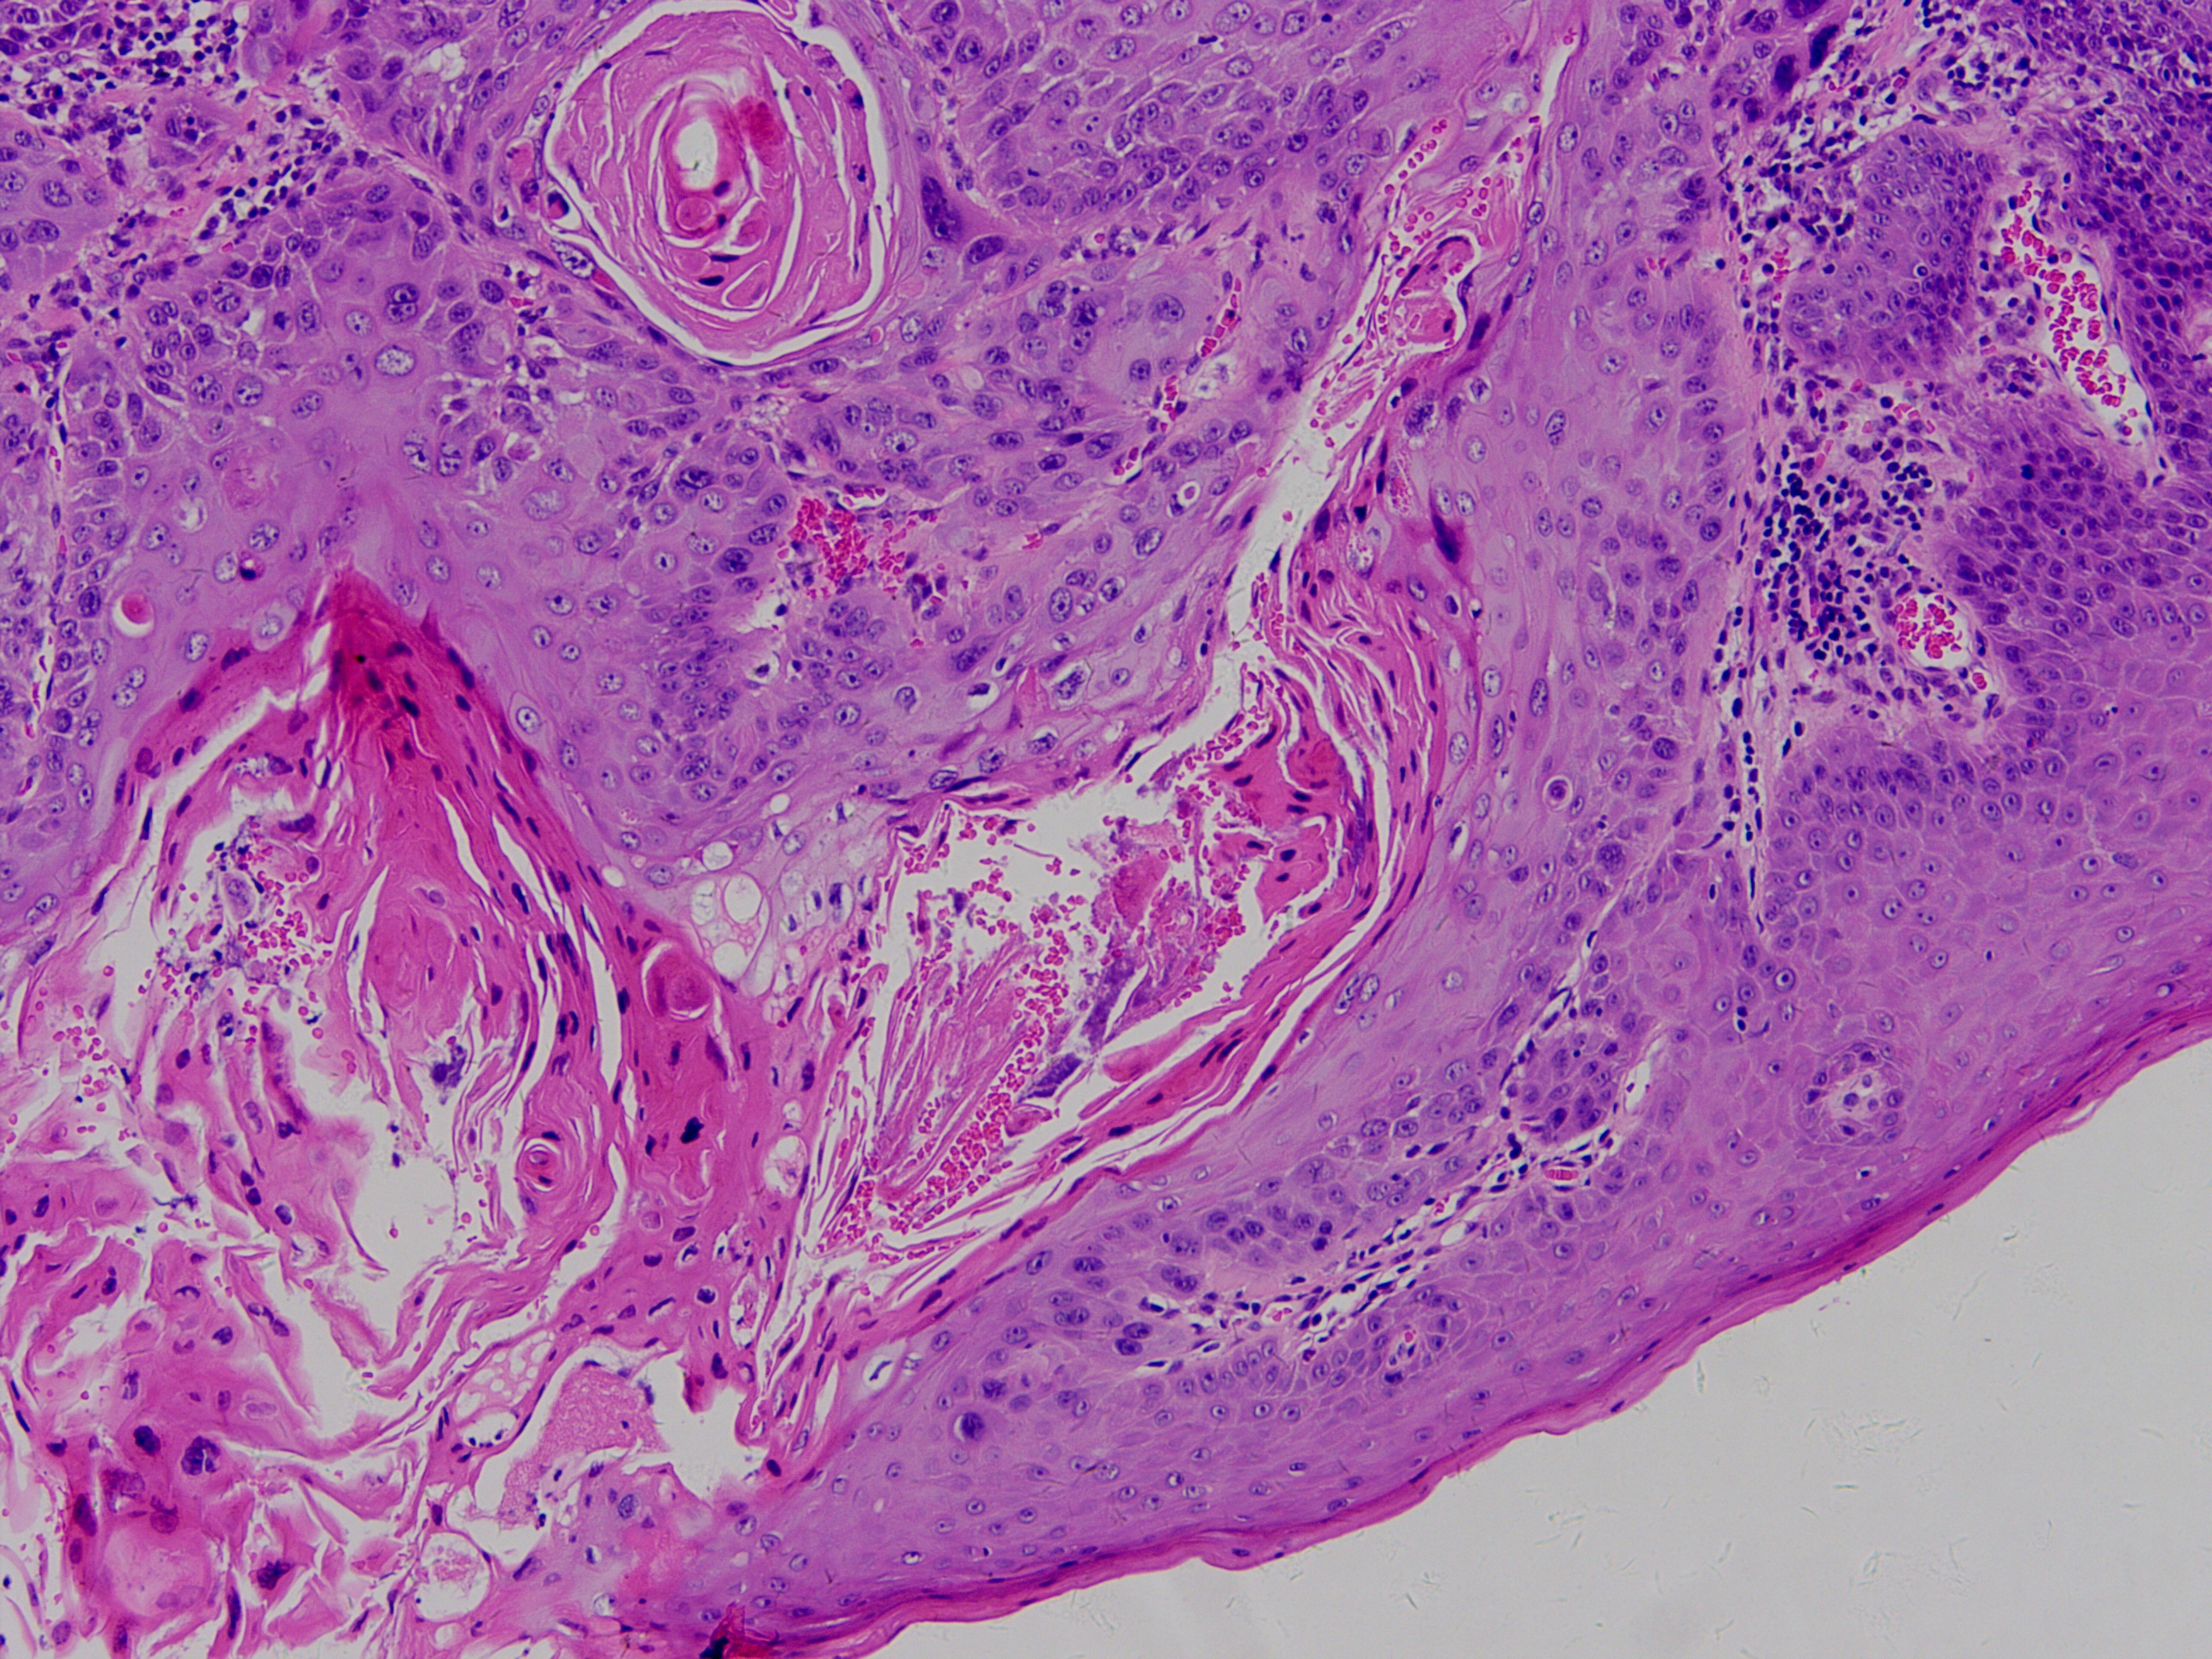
Image 1: H&E stain, ×100.
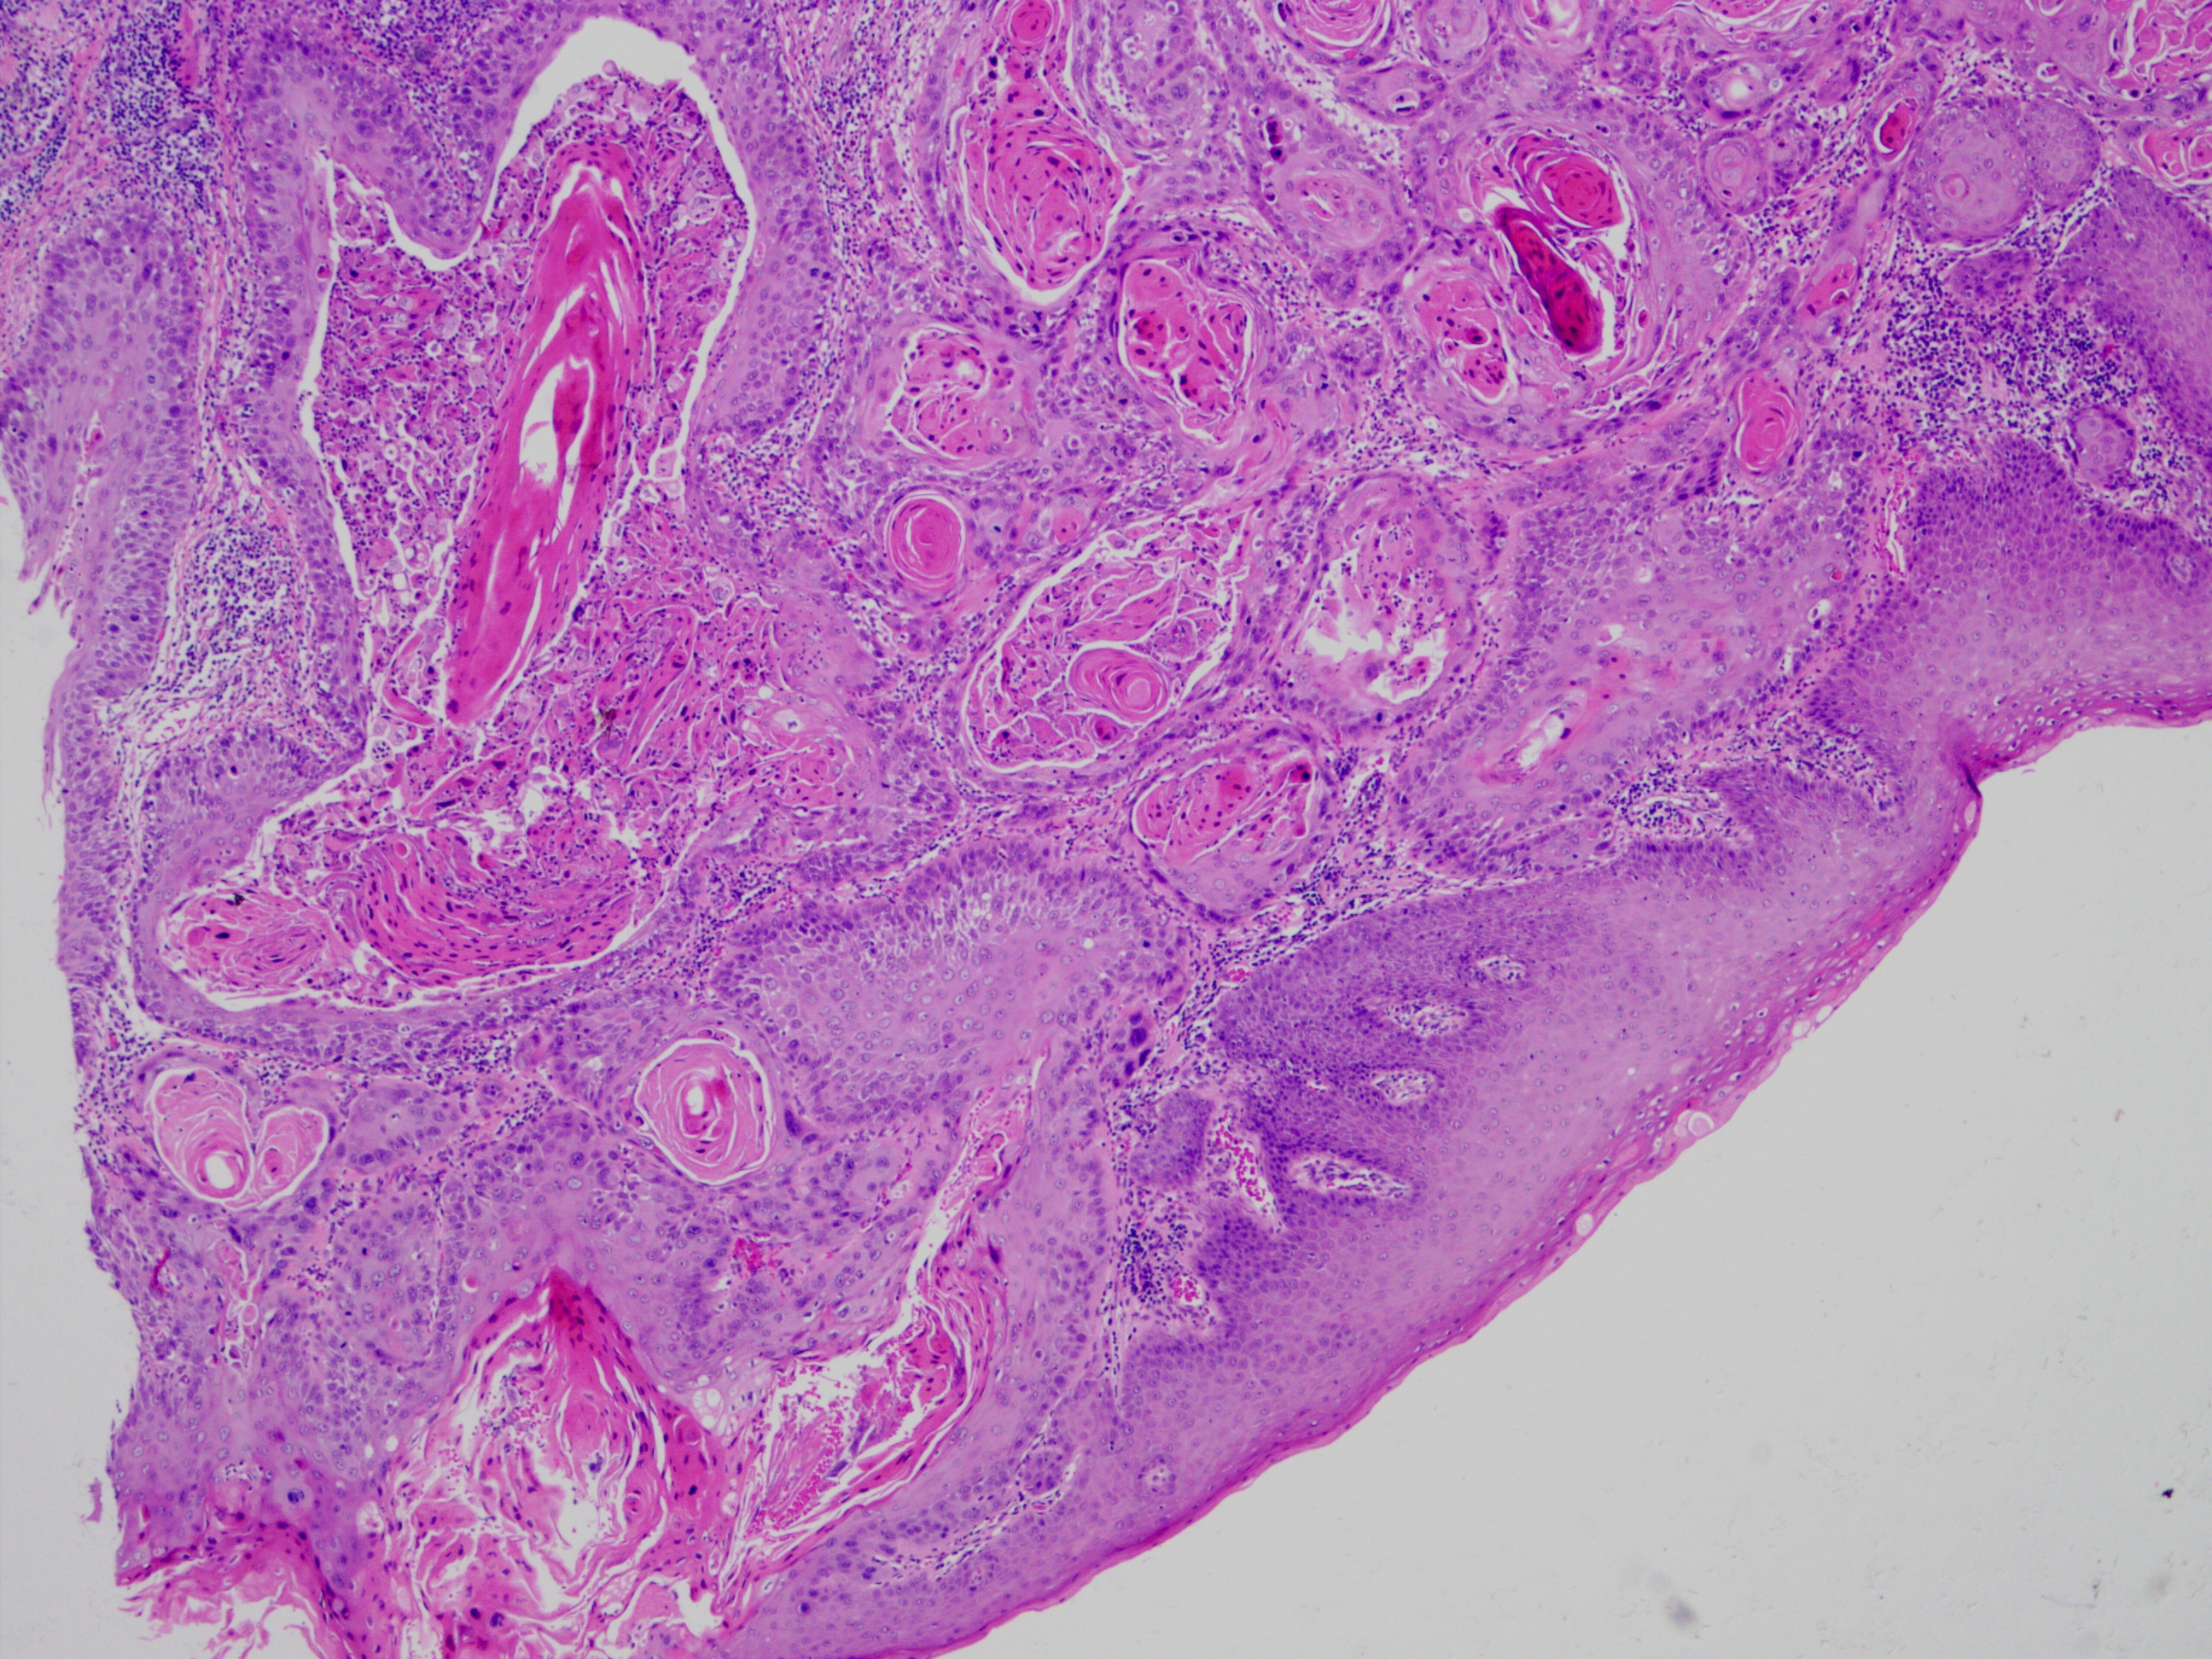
Image 2: H&E stain, ×40.
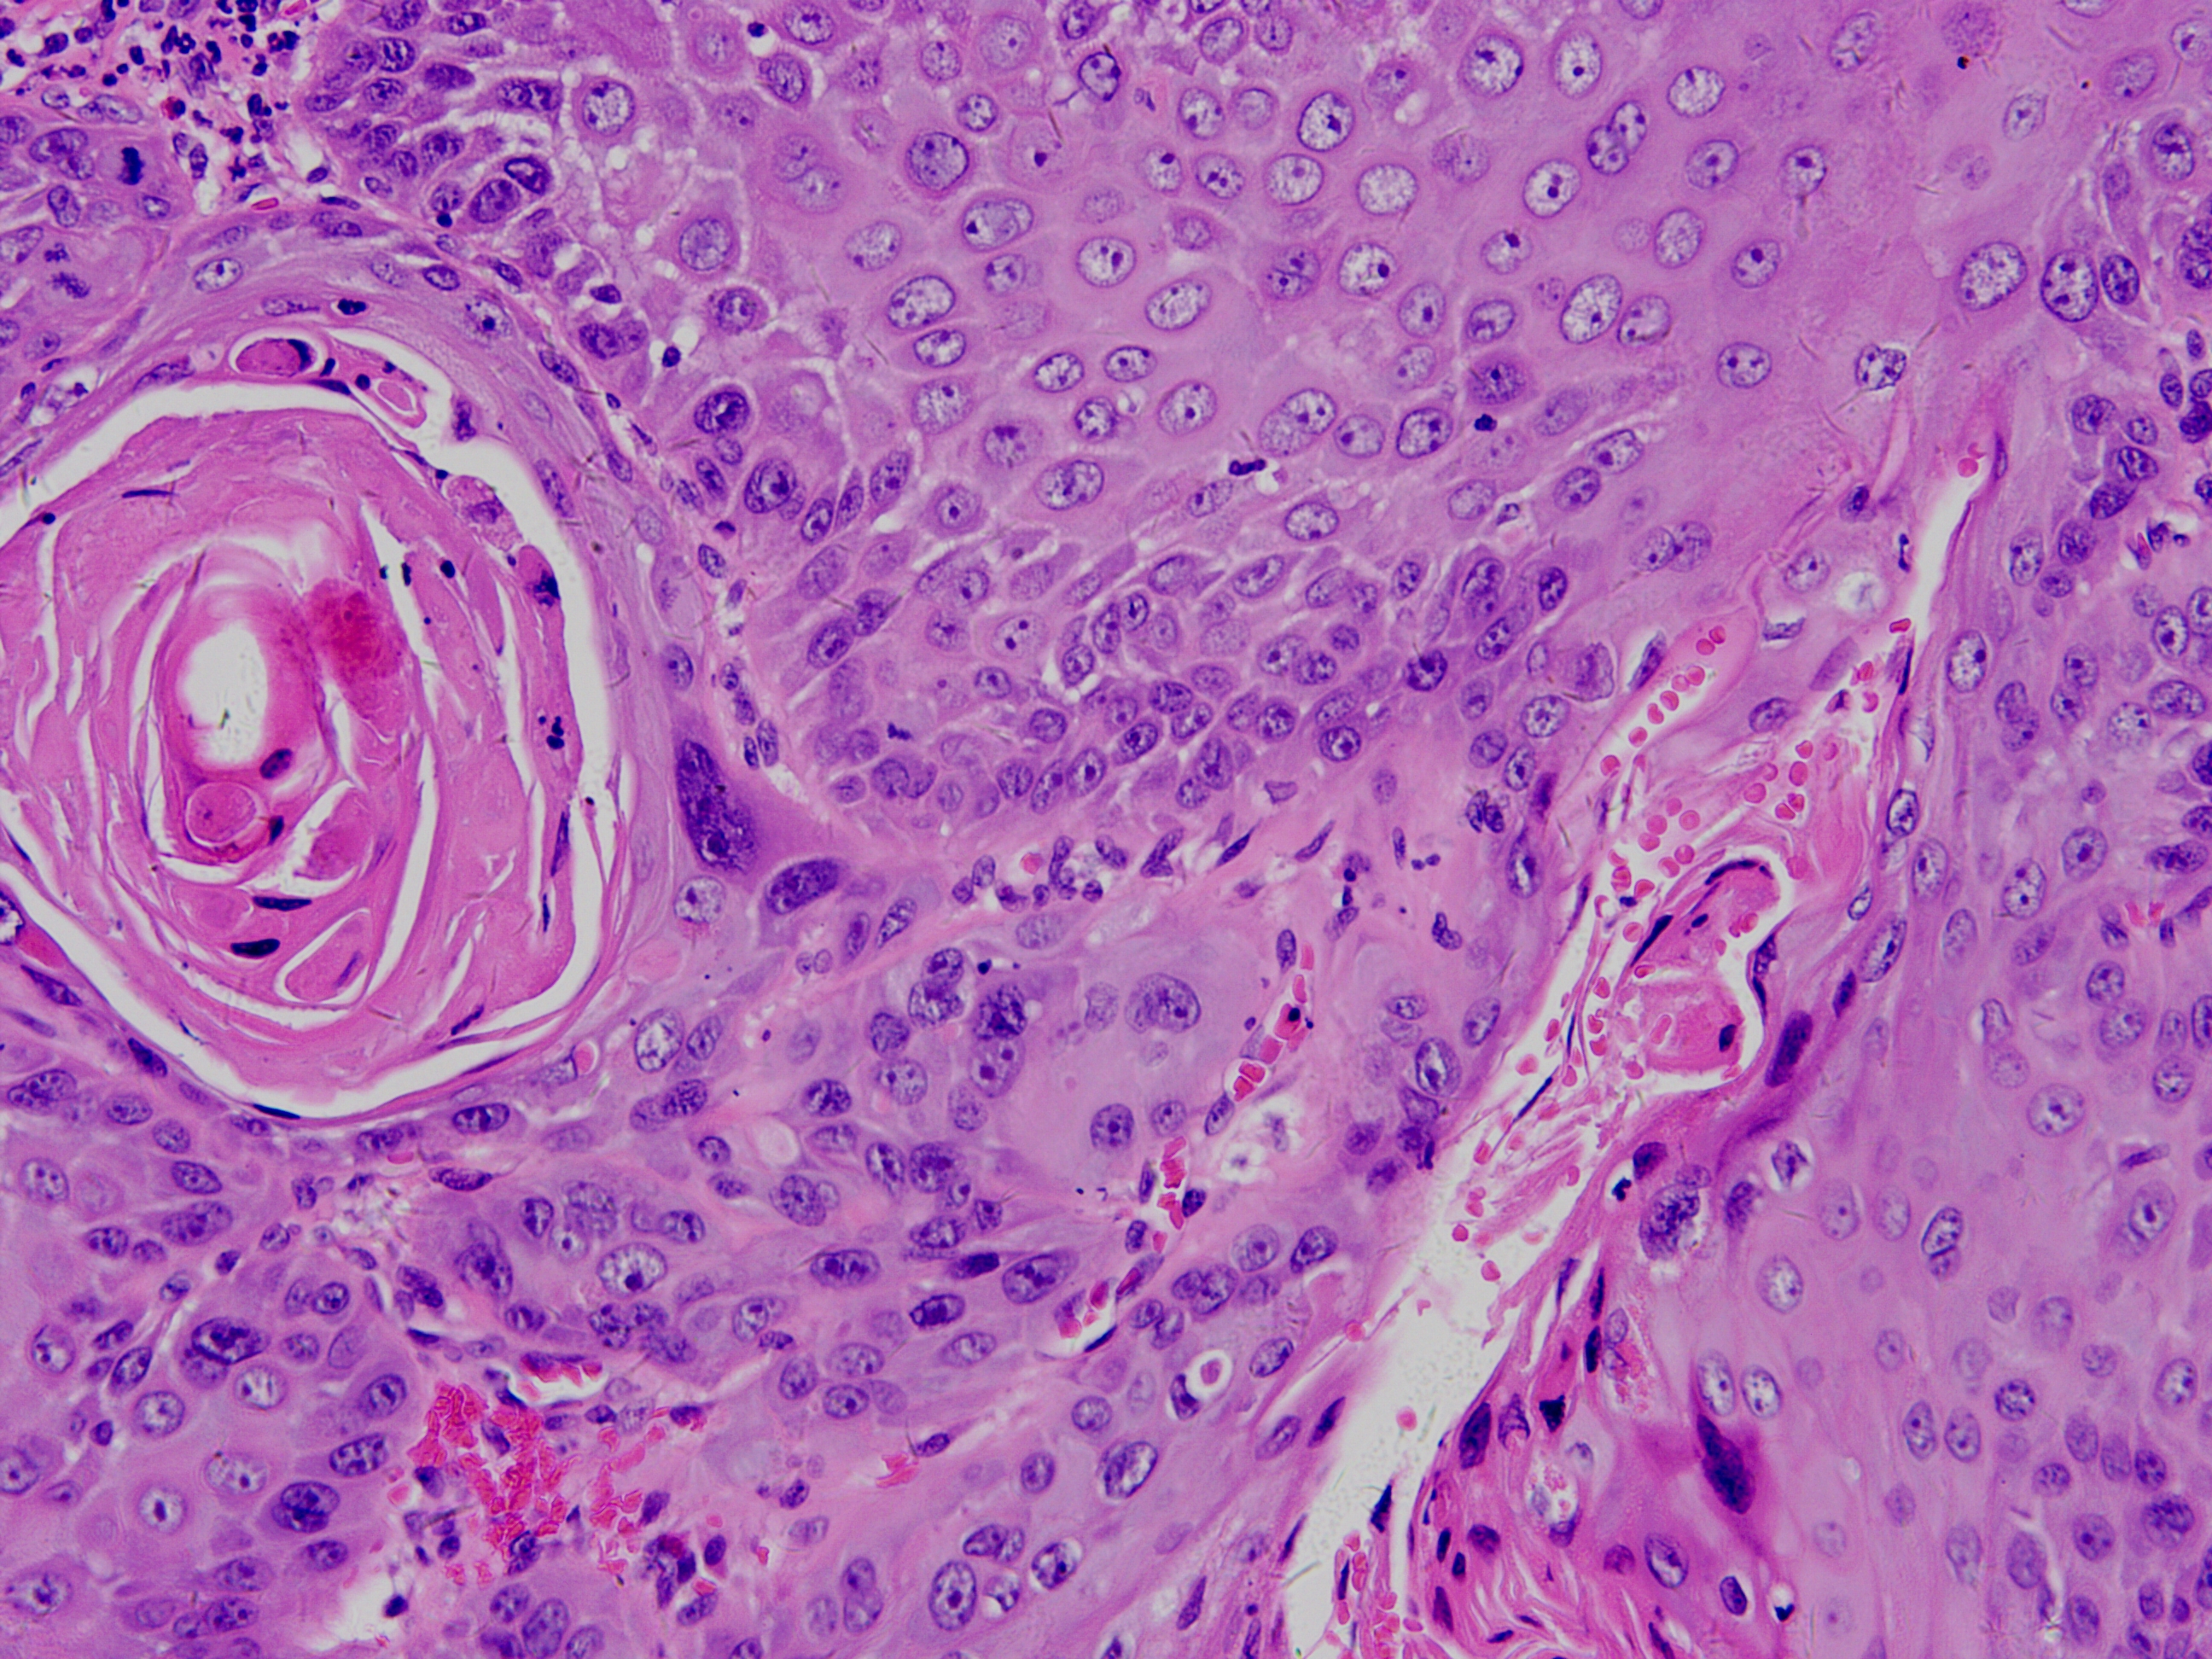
Image 3: H&E stain, ×200.
H&E-stained tissue from a patient who had surgery for a lesion of the tongue. The photos show the tumor.
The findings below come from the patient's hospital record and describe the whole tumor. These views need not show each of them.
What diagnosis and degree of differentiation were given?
Squamous cell carcinoma (SCC), moderately differentiated.
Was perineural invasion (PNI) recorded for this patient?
No, none was recorded.
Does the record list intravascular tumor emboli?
No.
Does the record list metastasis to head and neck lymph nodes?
No.
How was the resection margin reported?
Clear of tumor.